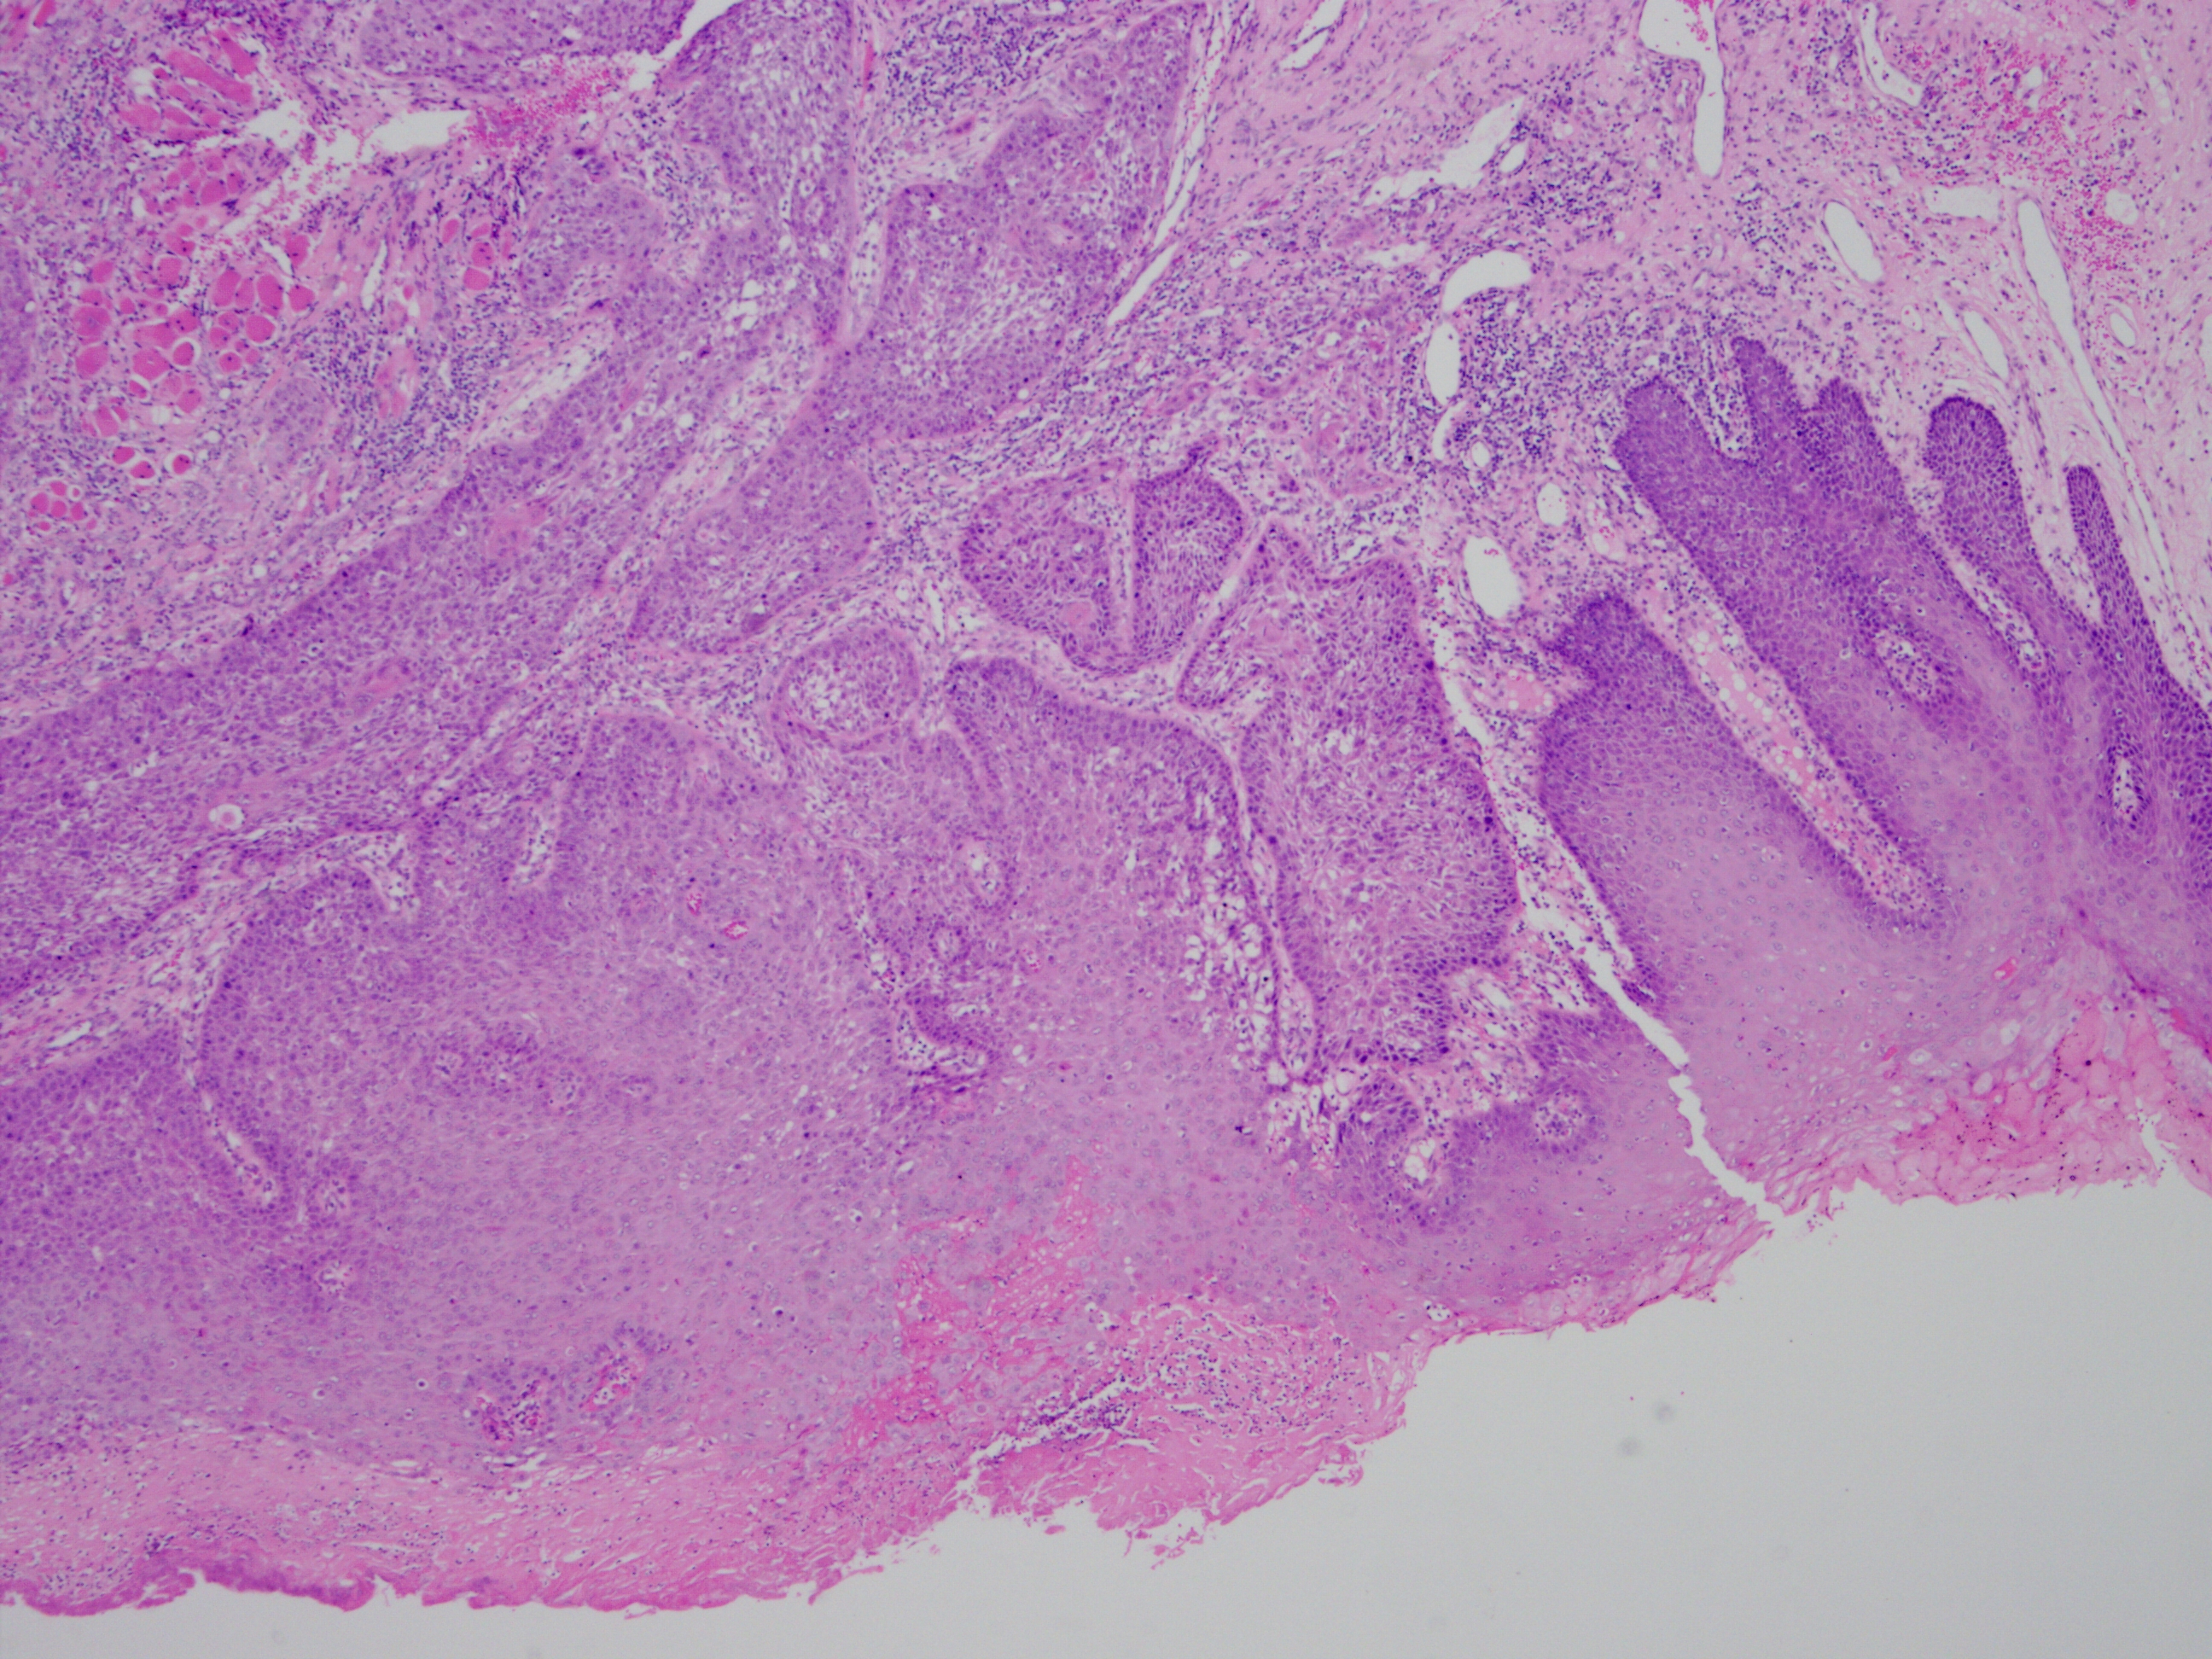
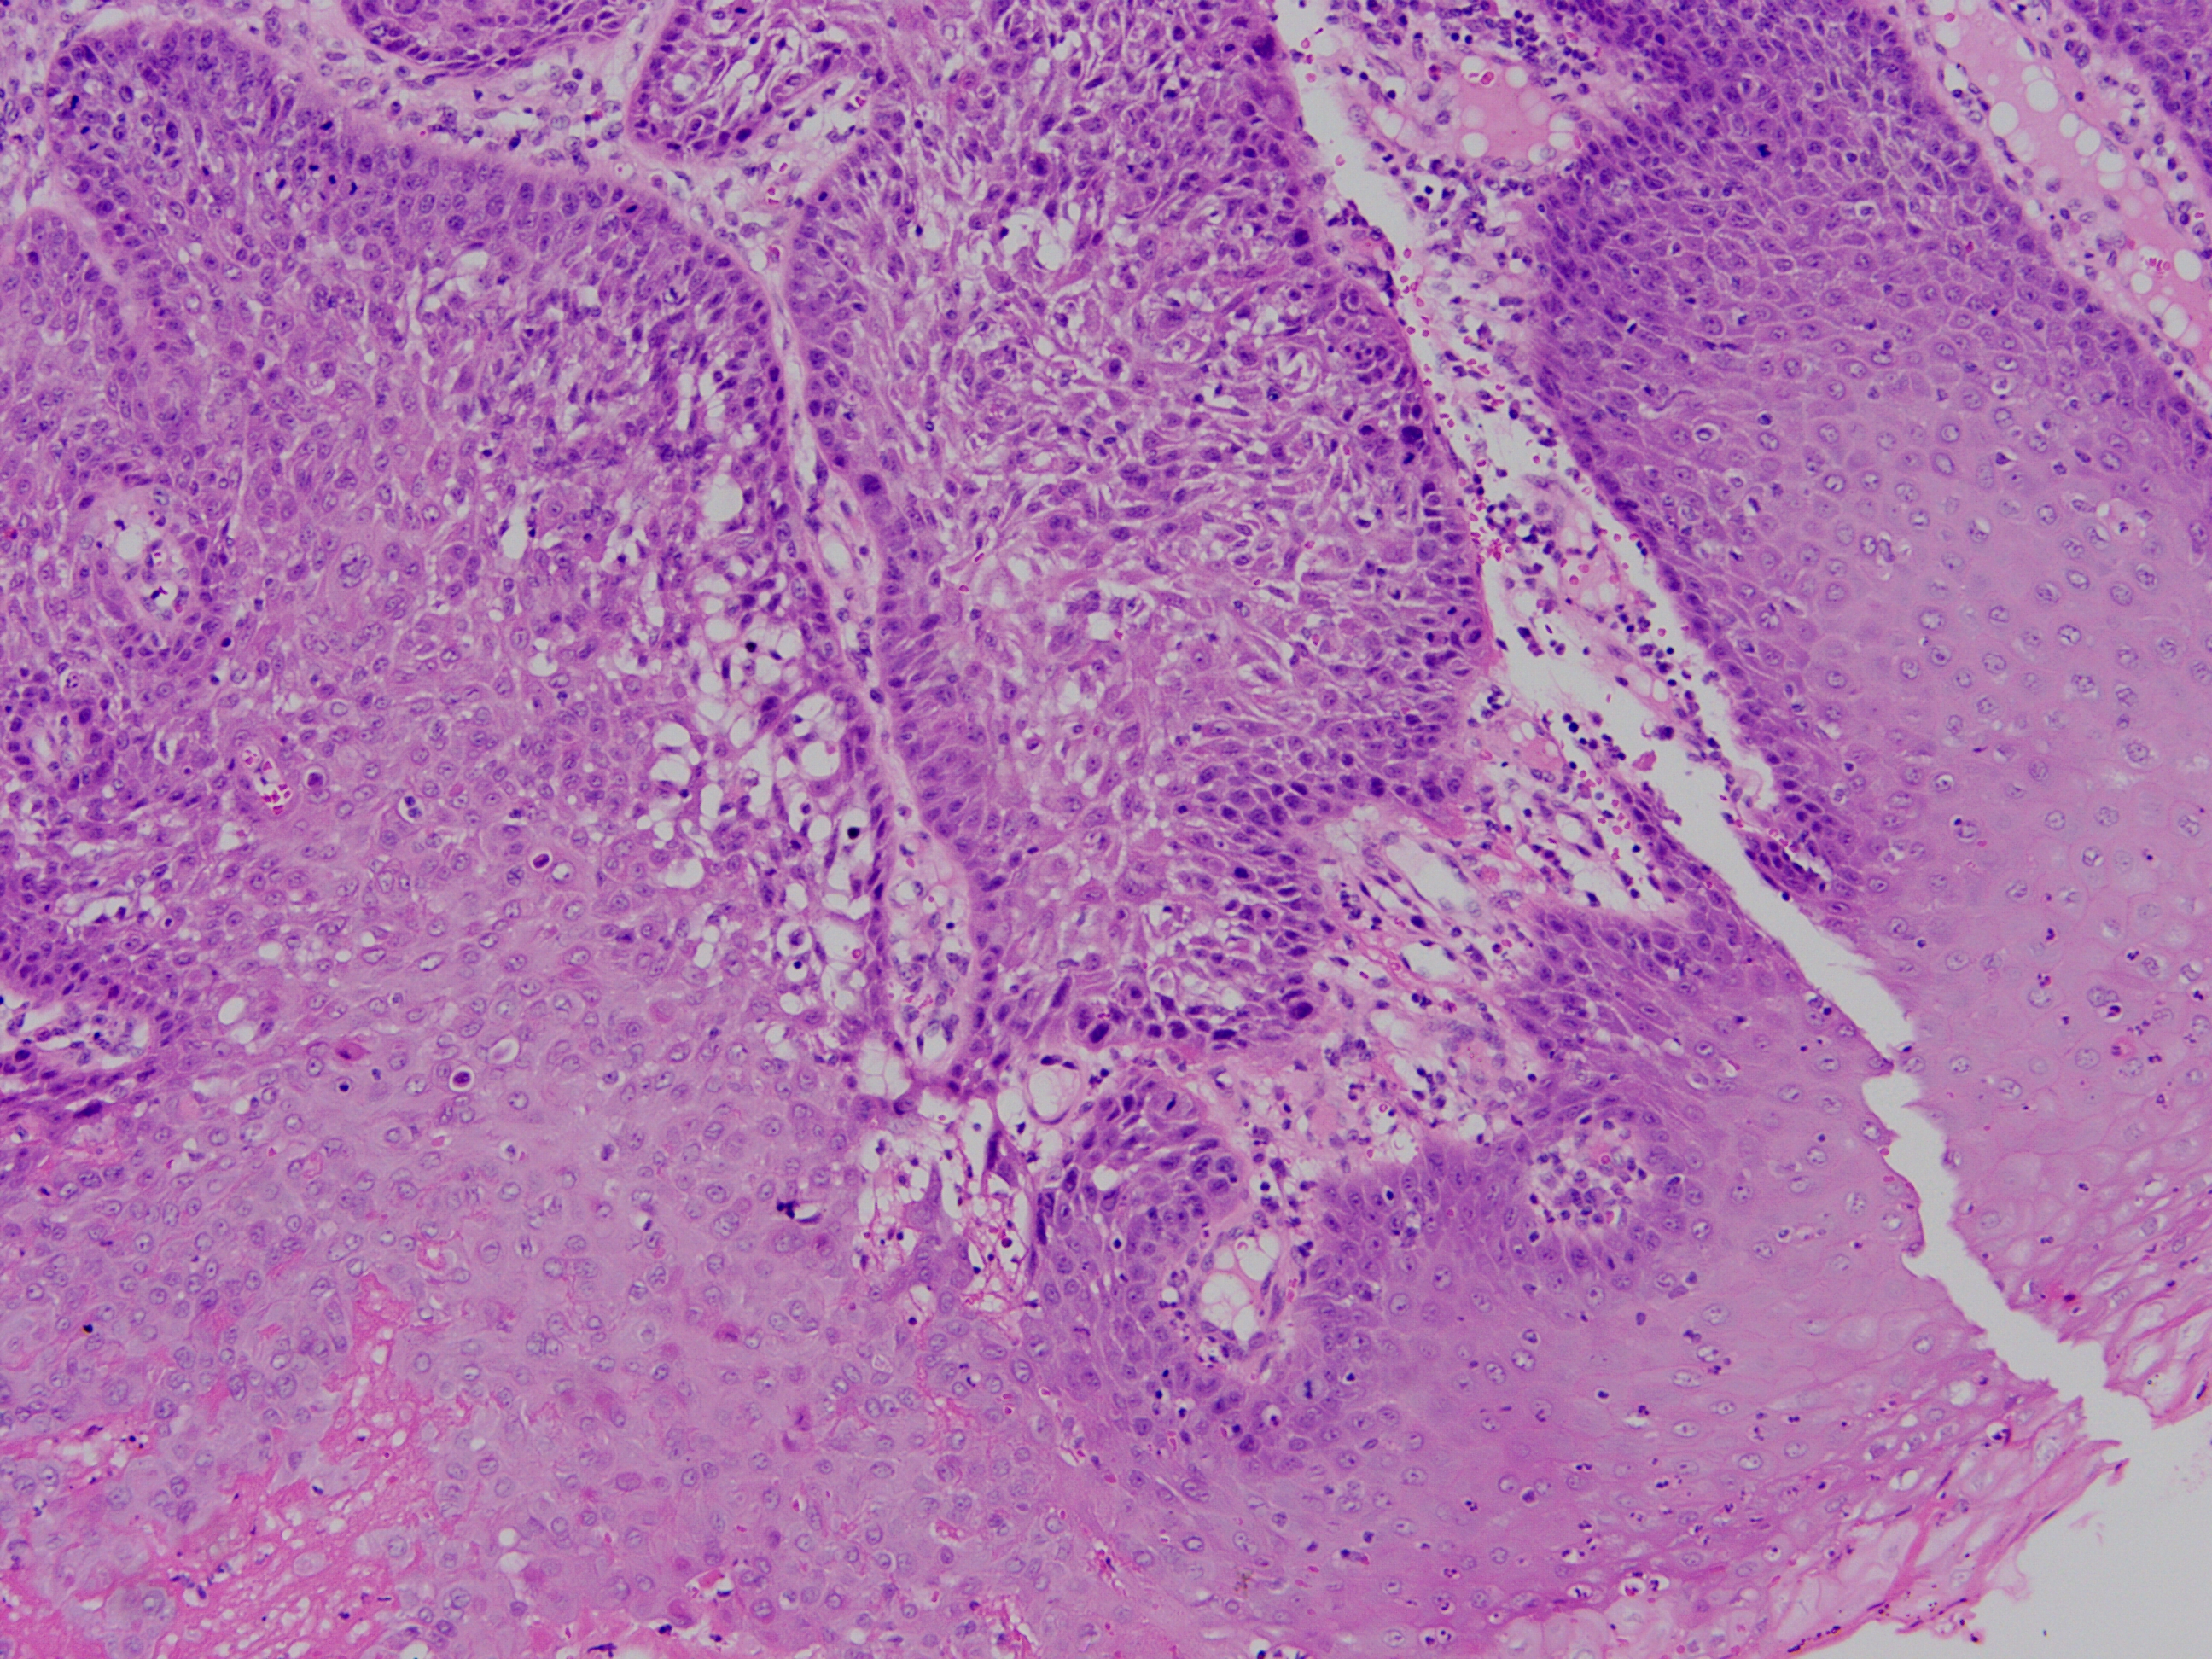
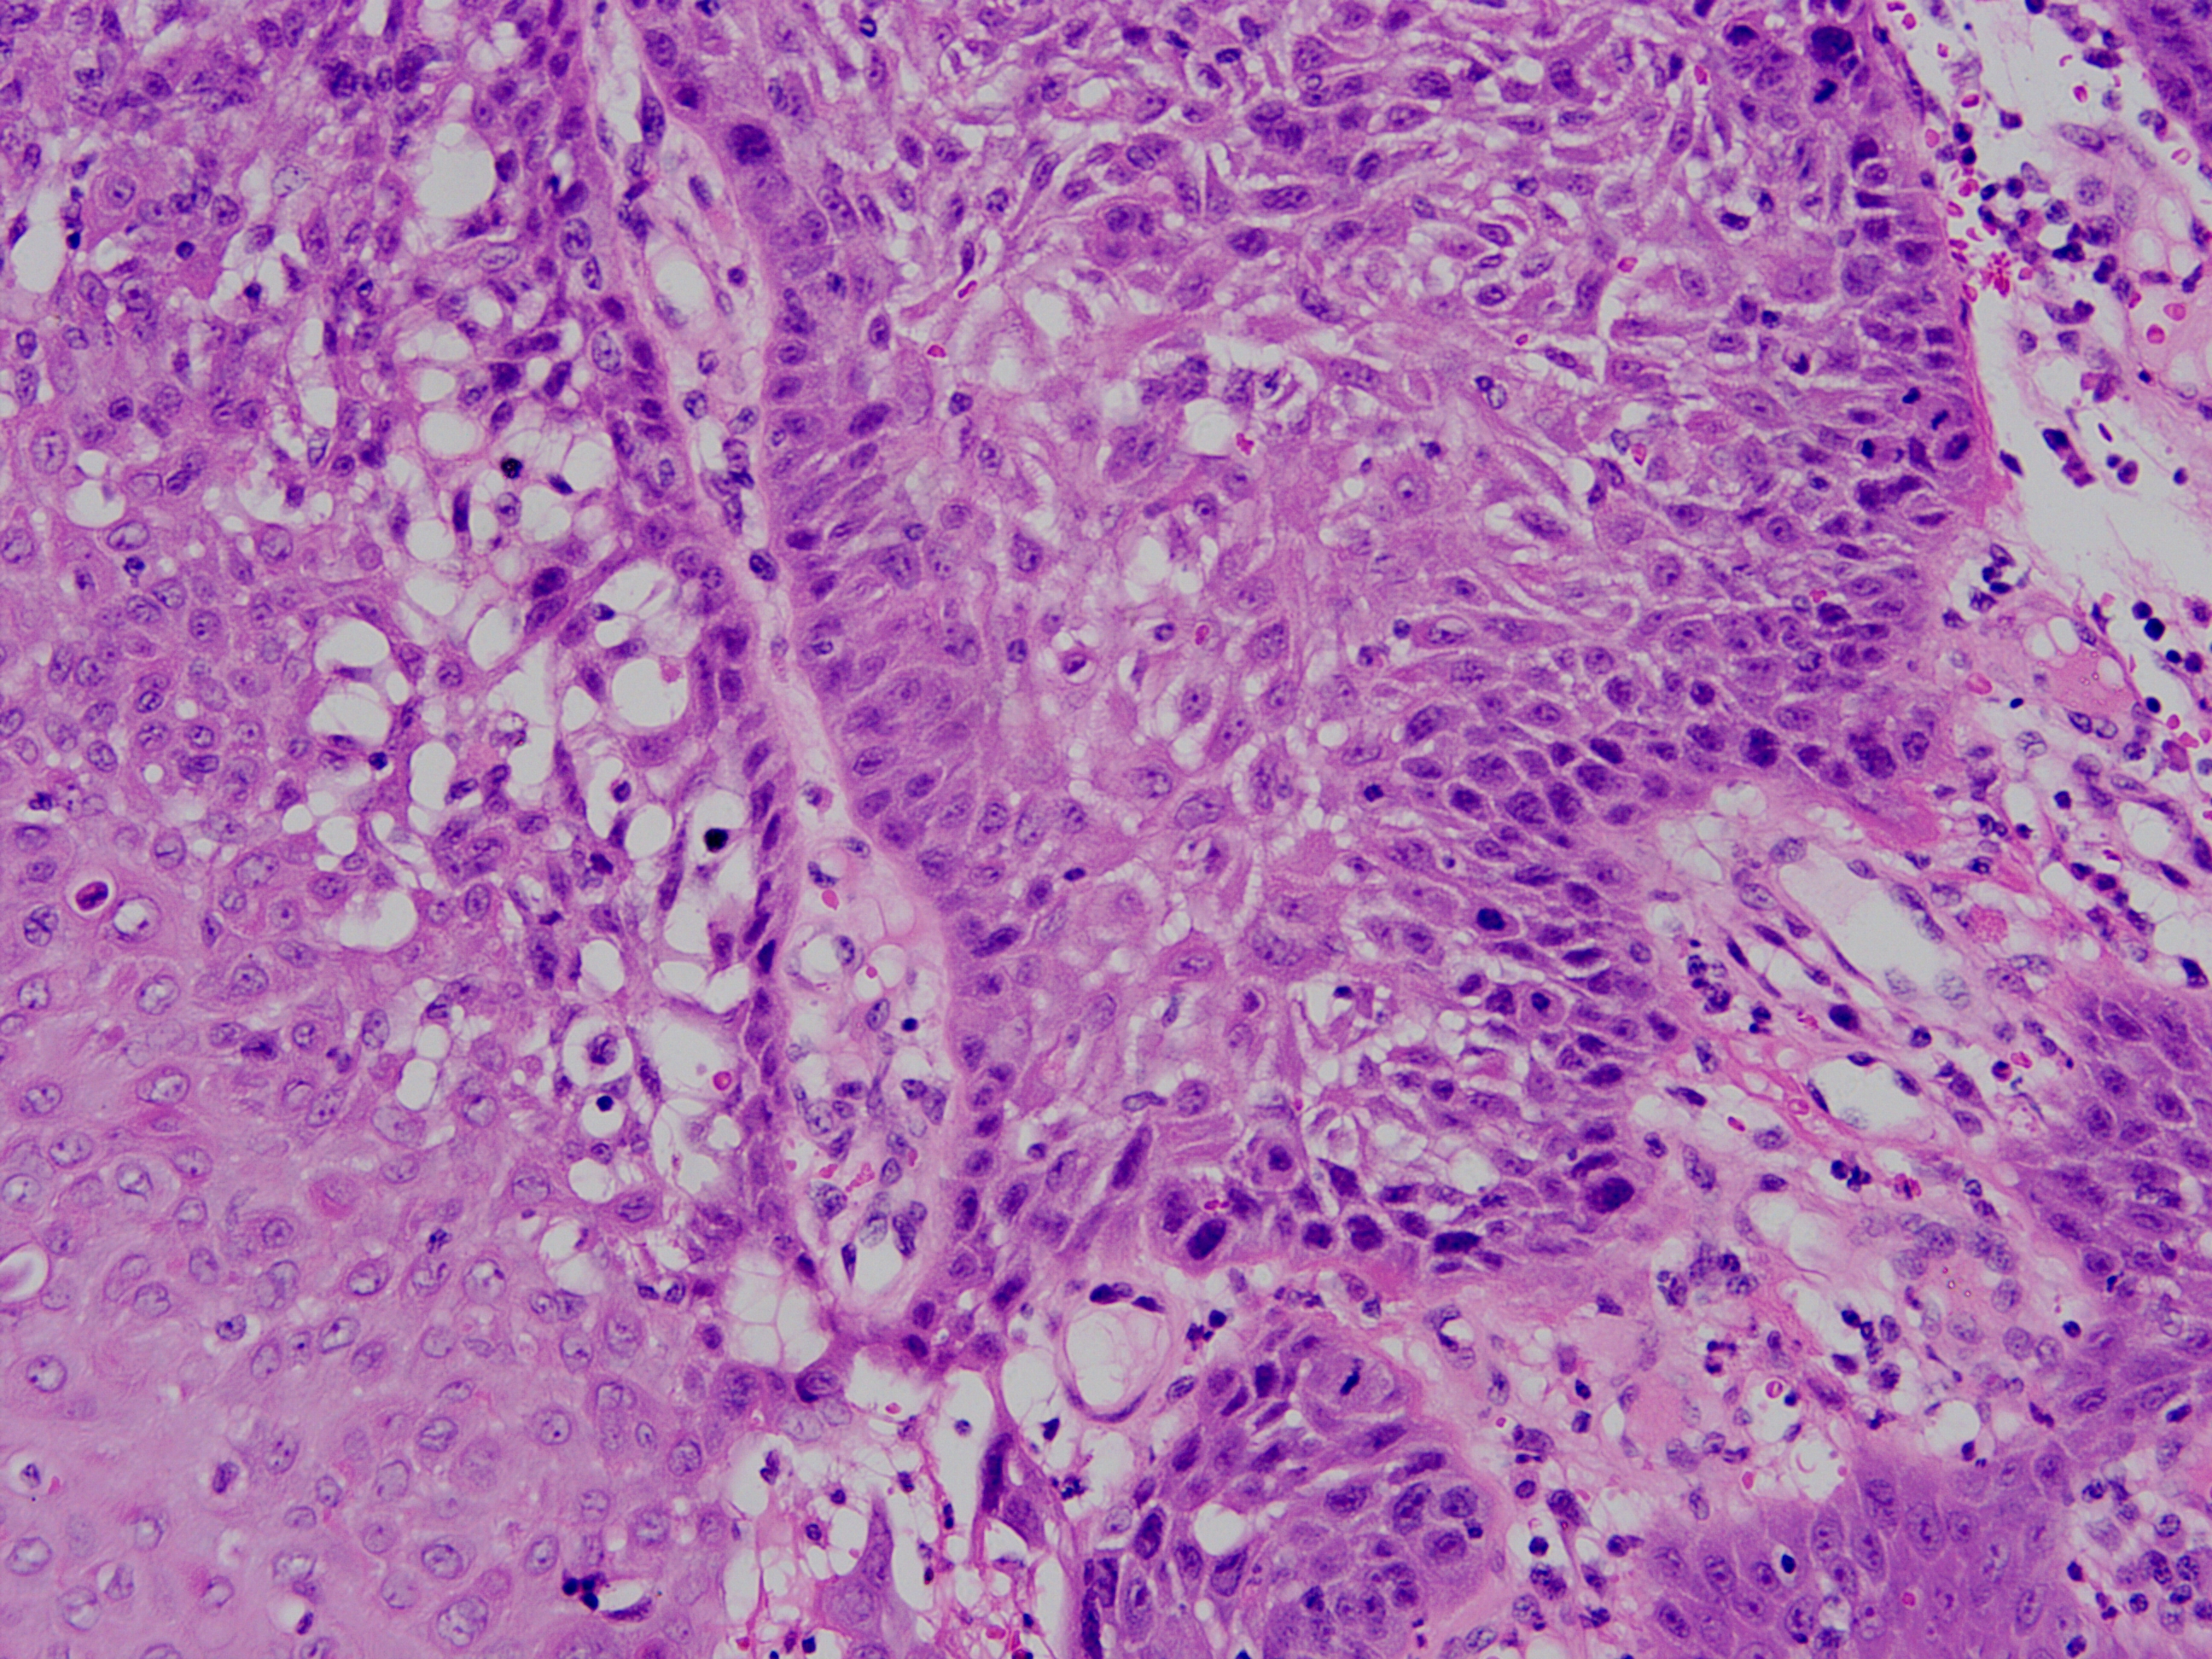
H&E-stained tissue from a patient who had surgery for a lesion of the tongue. The photos show the tumor at total magnifications of 40×, 100× and 200×, in that order.
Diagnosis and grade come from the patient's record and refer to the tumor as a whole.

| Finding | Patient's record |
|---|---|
| Diagnosis | oral squamous cell carcinoma |
| Tumor differentiation | moderately differentiated |